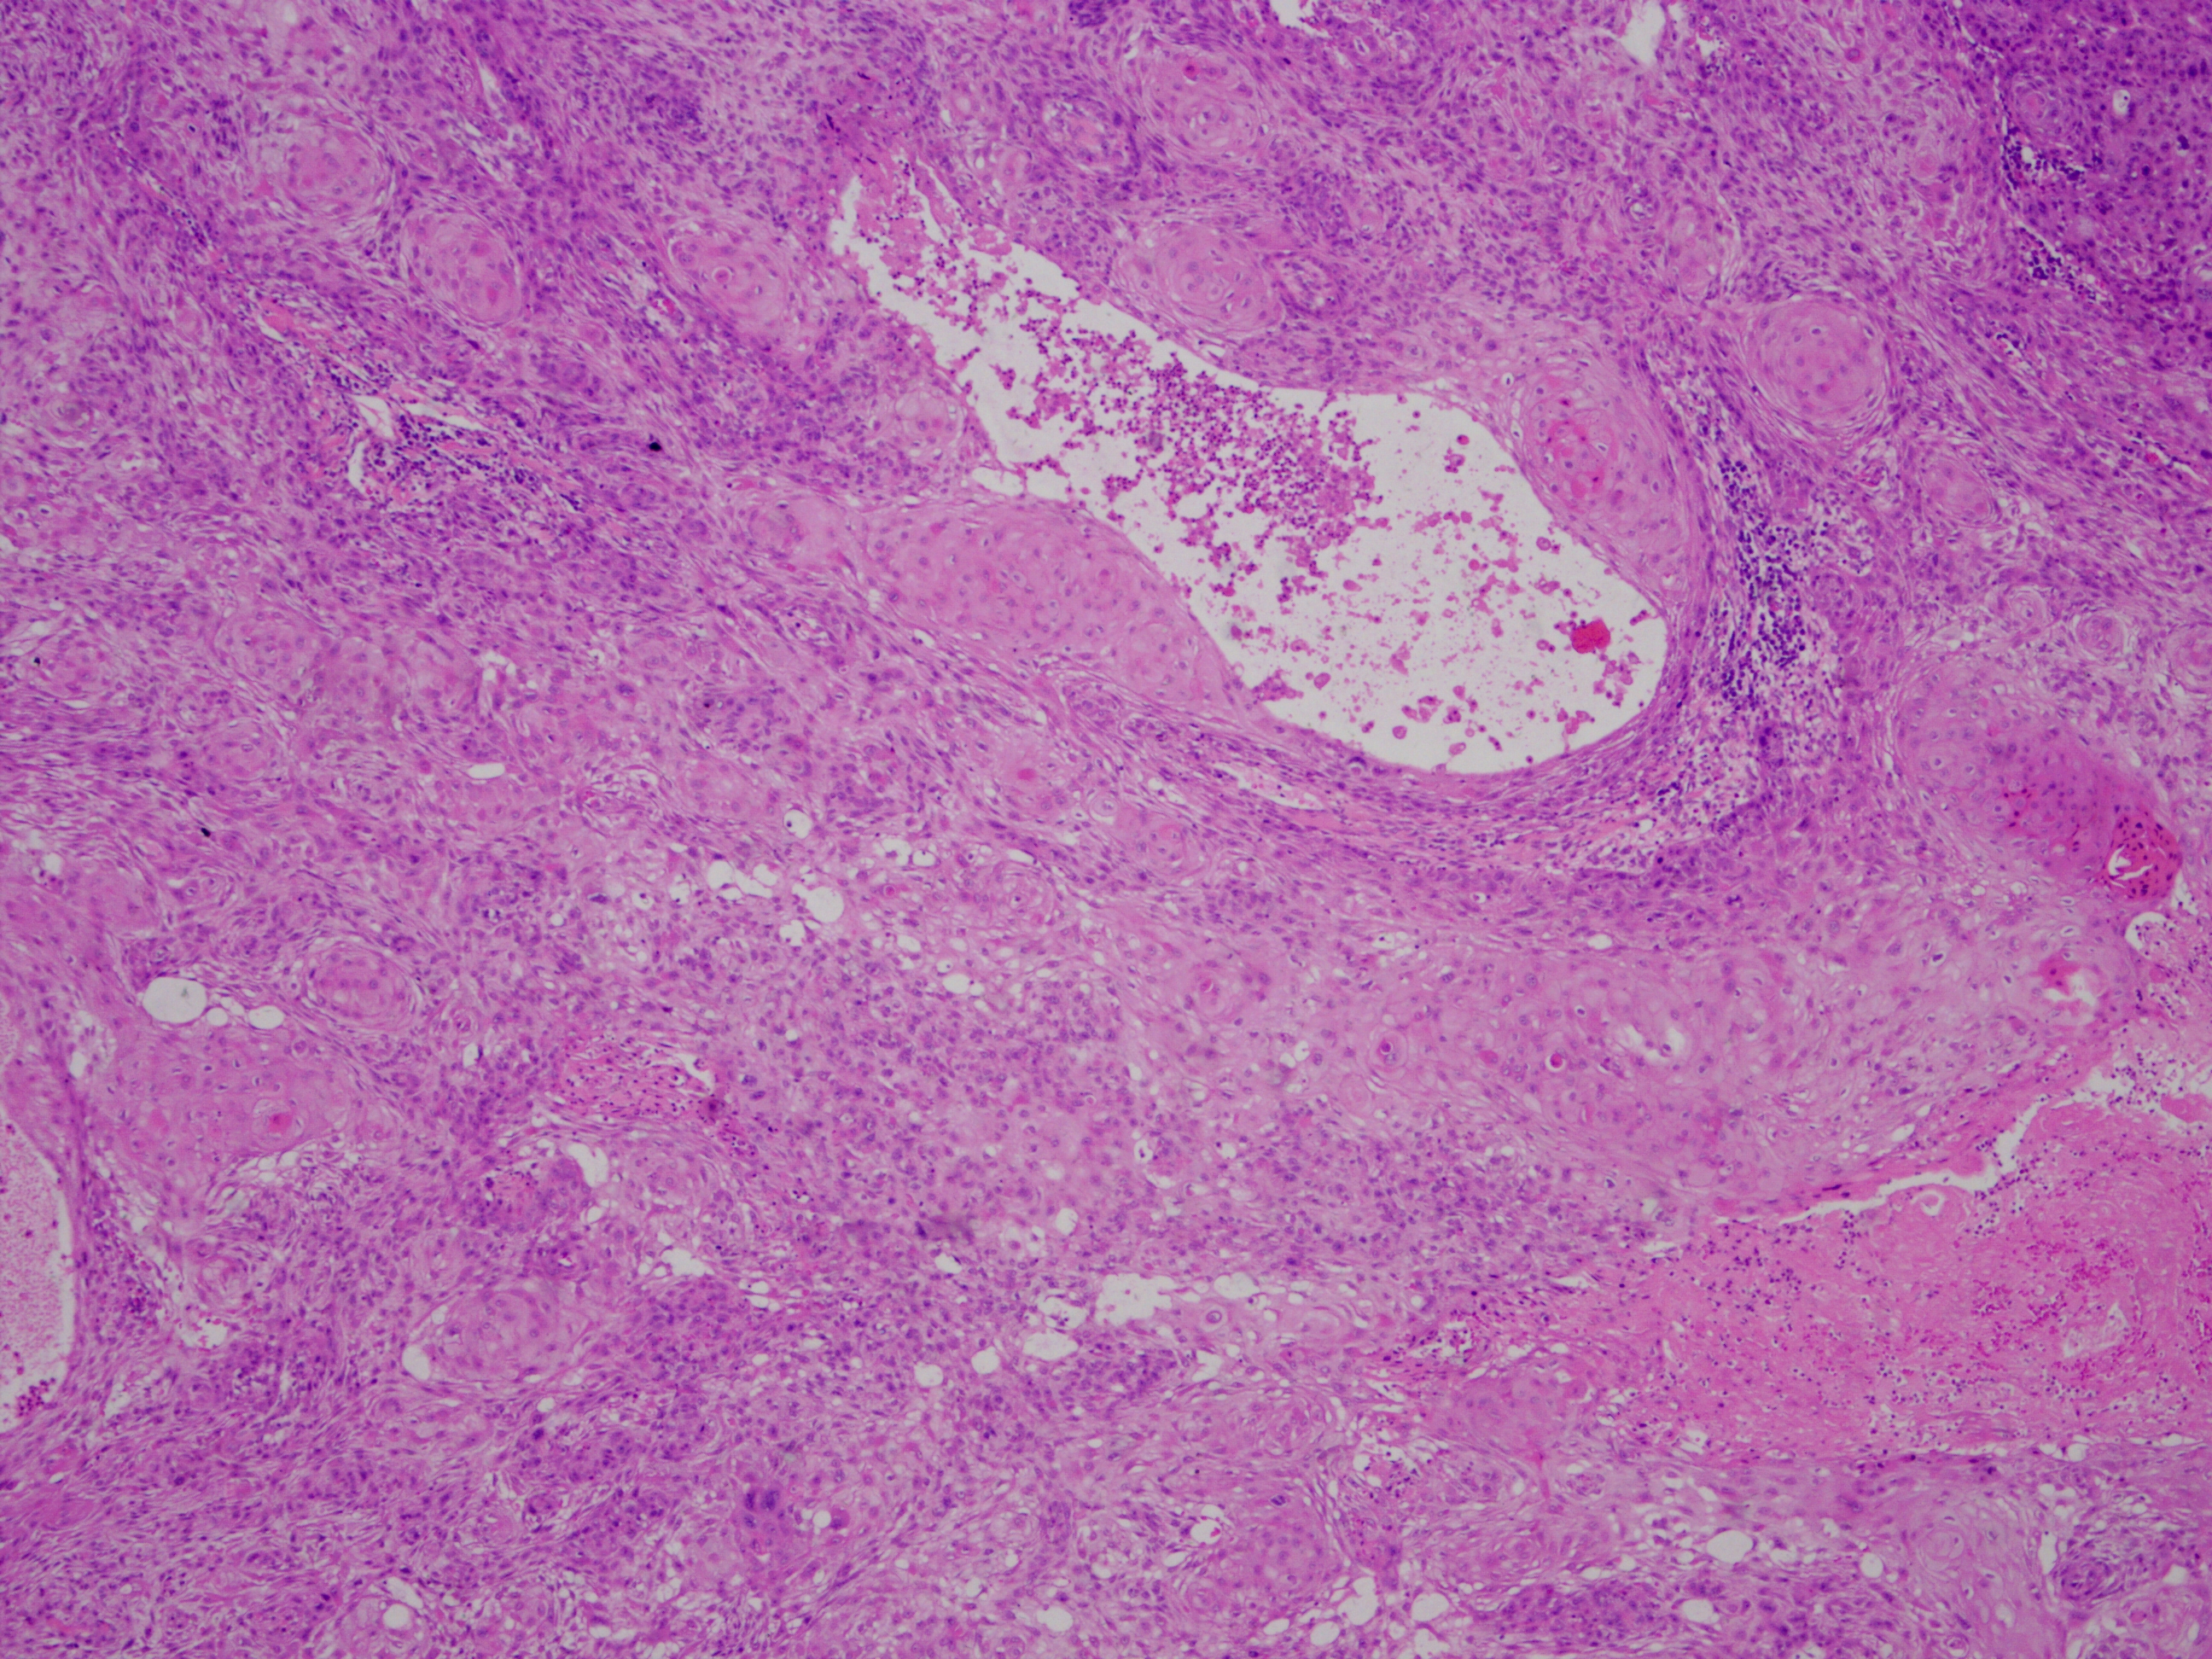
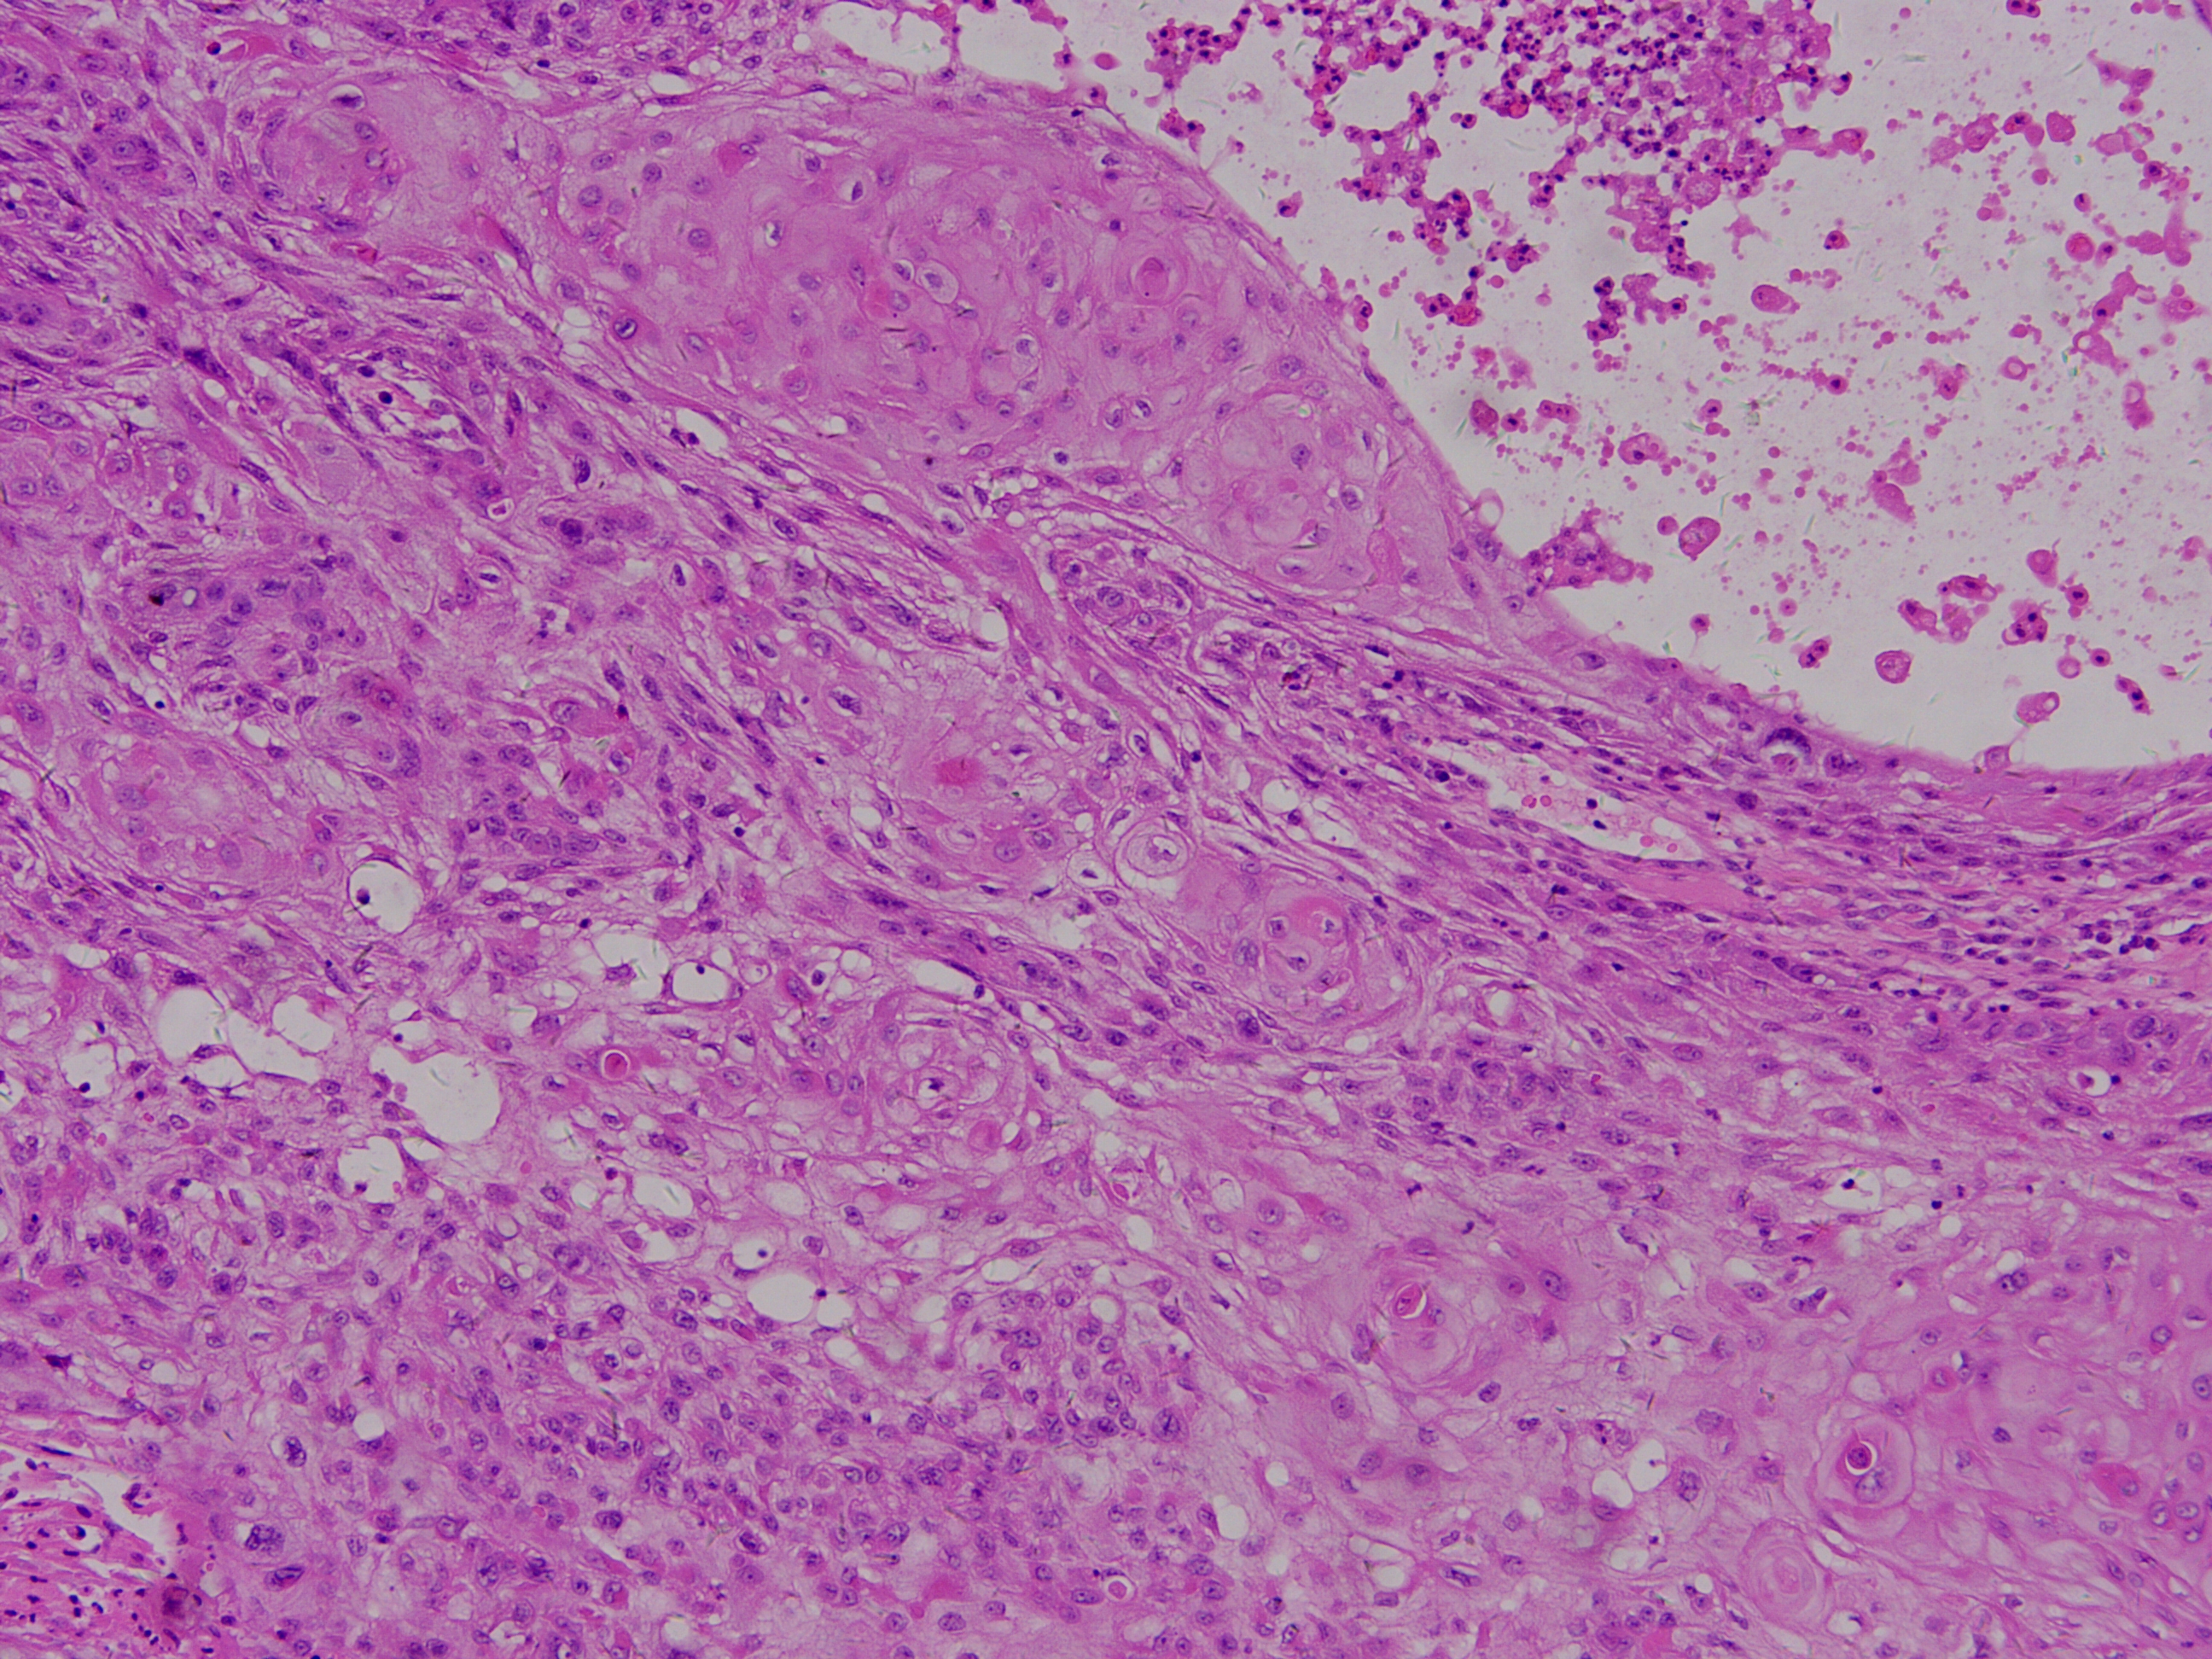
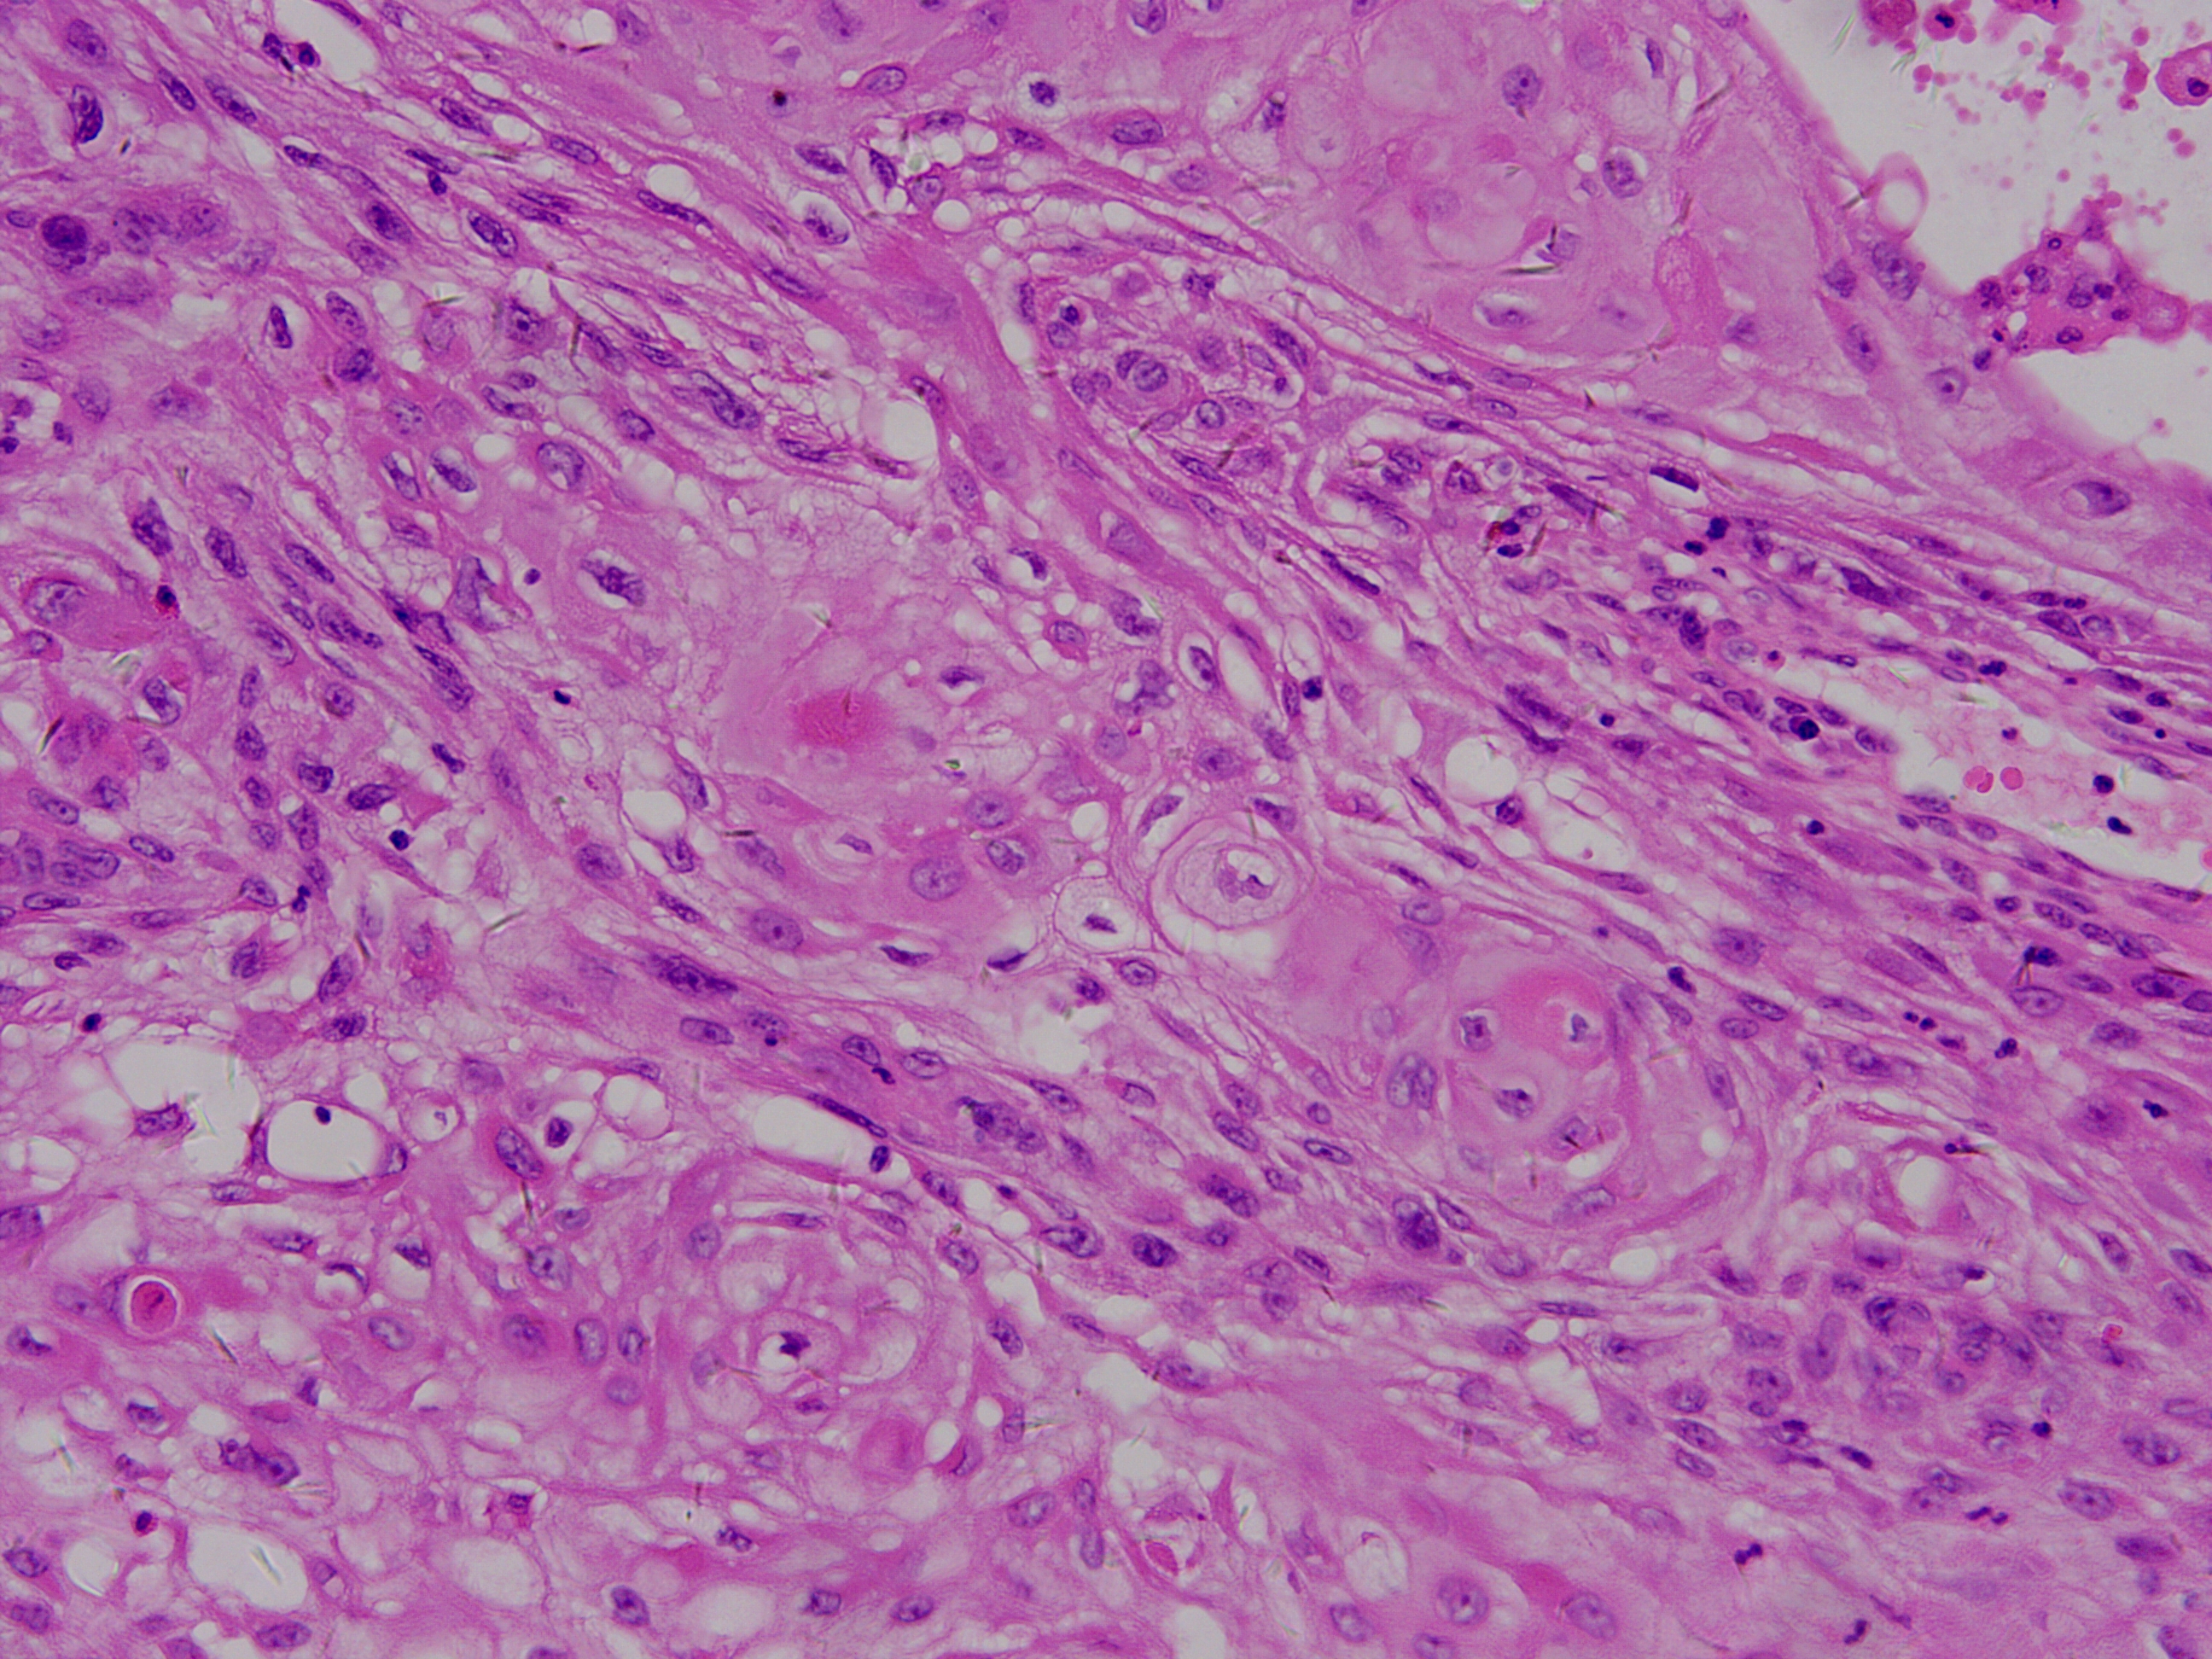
Three microscope photos with objectives of 4×, 10× and 20×, in that order: a lesion removed from the tongue, stained with H&E, showing the central part of the tumor.
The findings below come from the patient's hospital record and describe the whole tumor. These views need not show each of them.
{
  "diagnosis": "oral squamous cell carcinoma",
  "differentiation": "moderately differentiated",
  "recorded_in_chart": {
    "vascular_invasion": false,
    "perineural_invasion": false,
    "lymph_node_metastasis": false,
    "resection_margin": "negative"
  }
}